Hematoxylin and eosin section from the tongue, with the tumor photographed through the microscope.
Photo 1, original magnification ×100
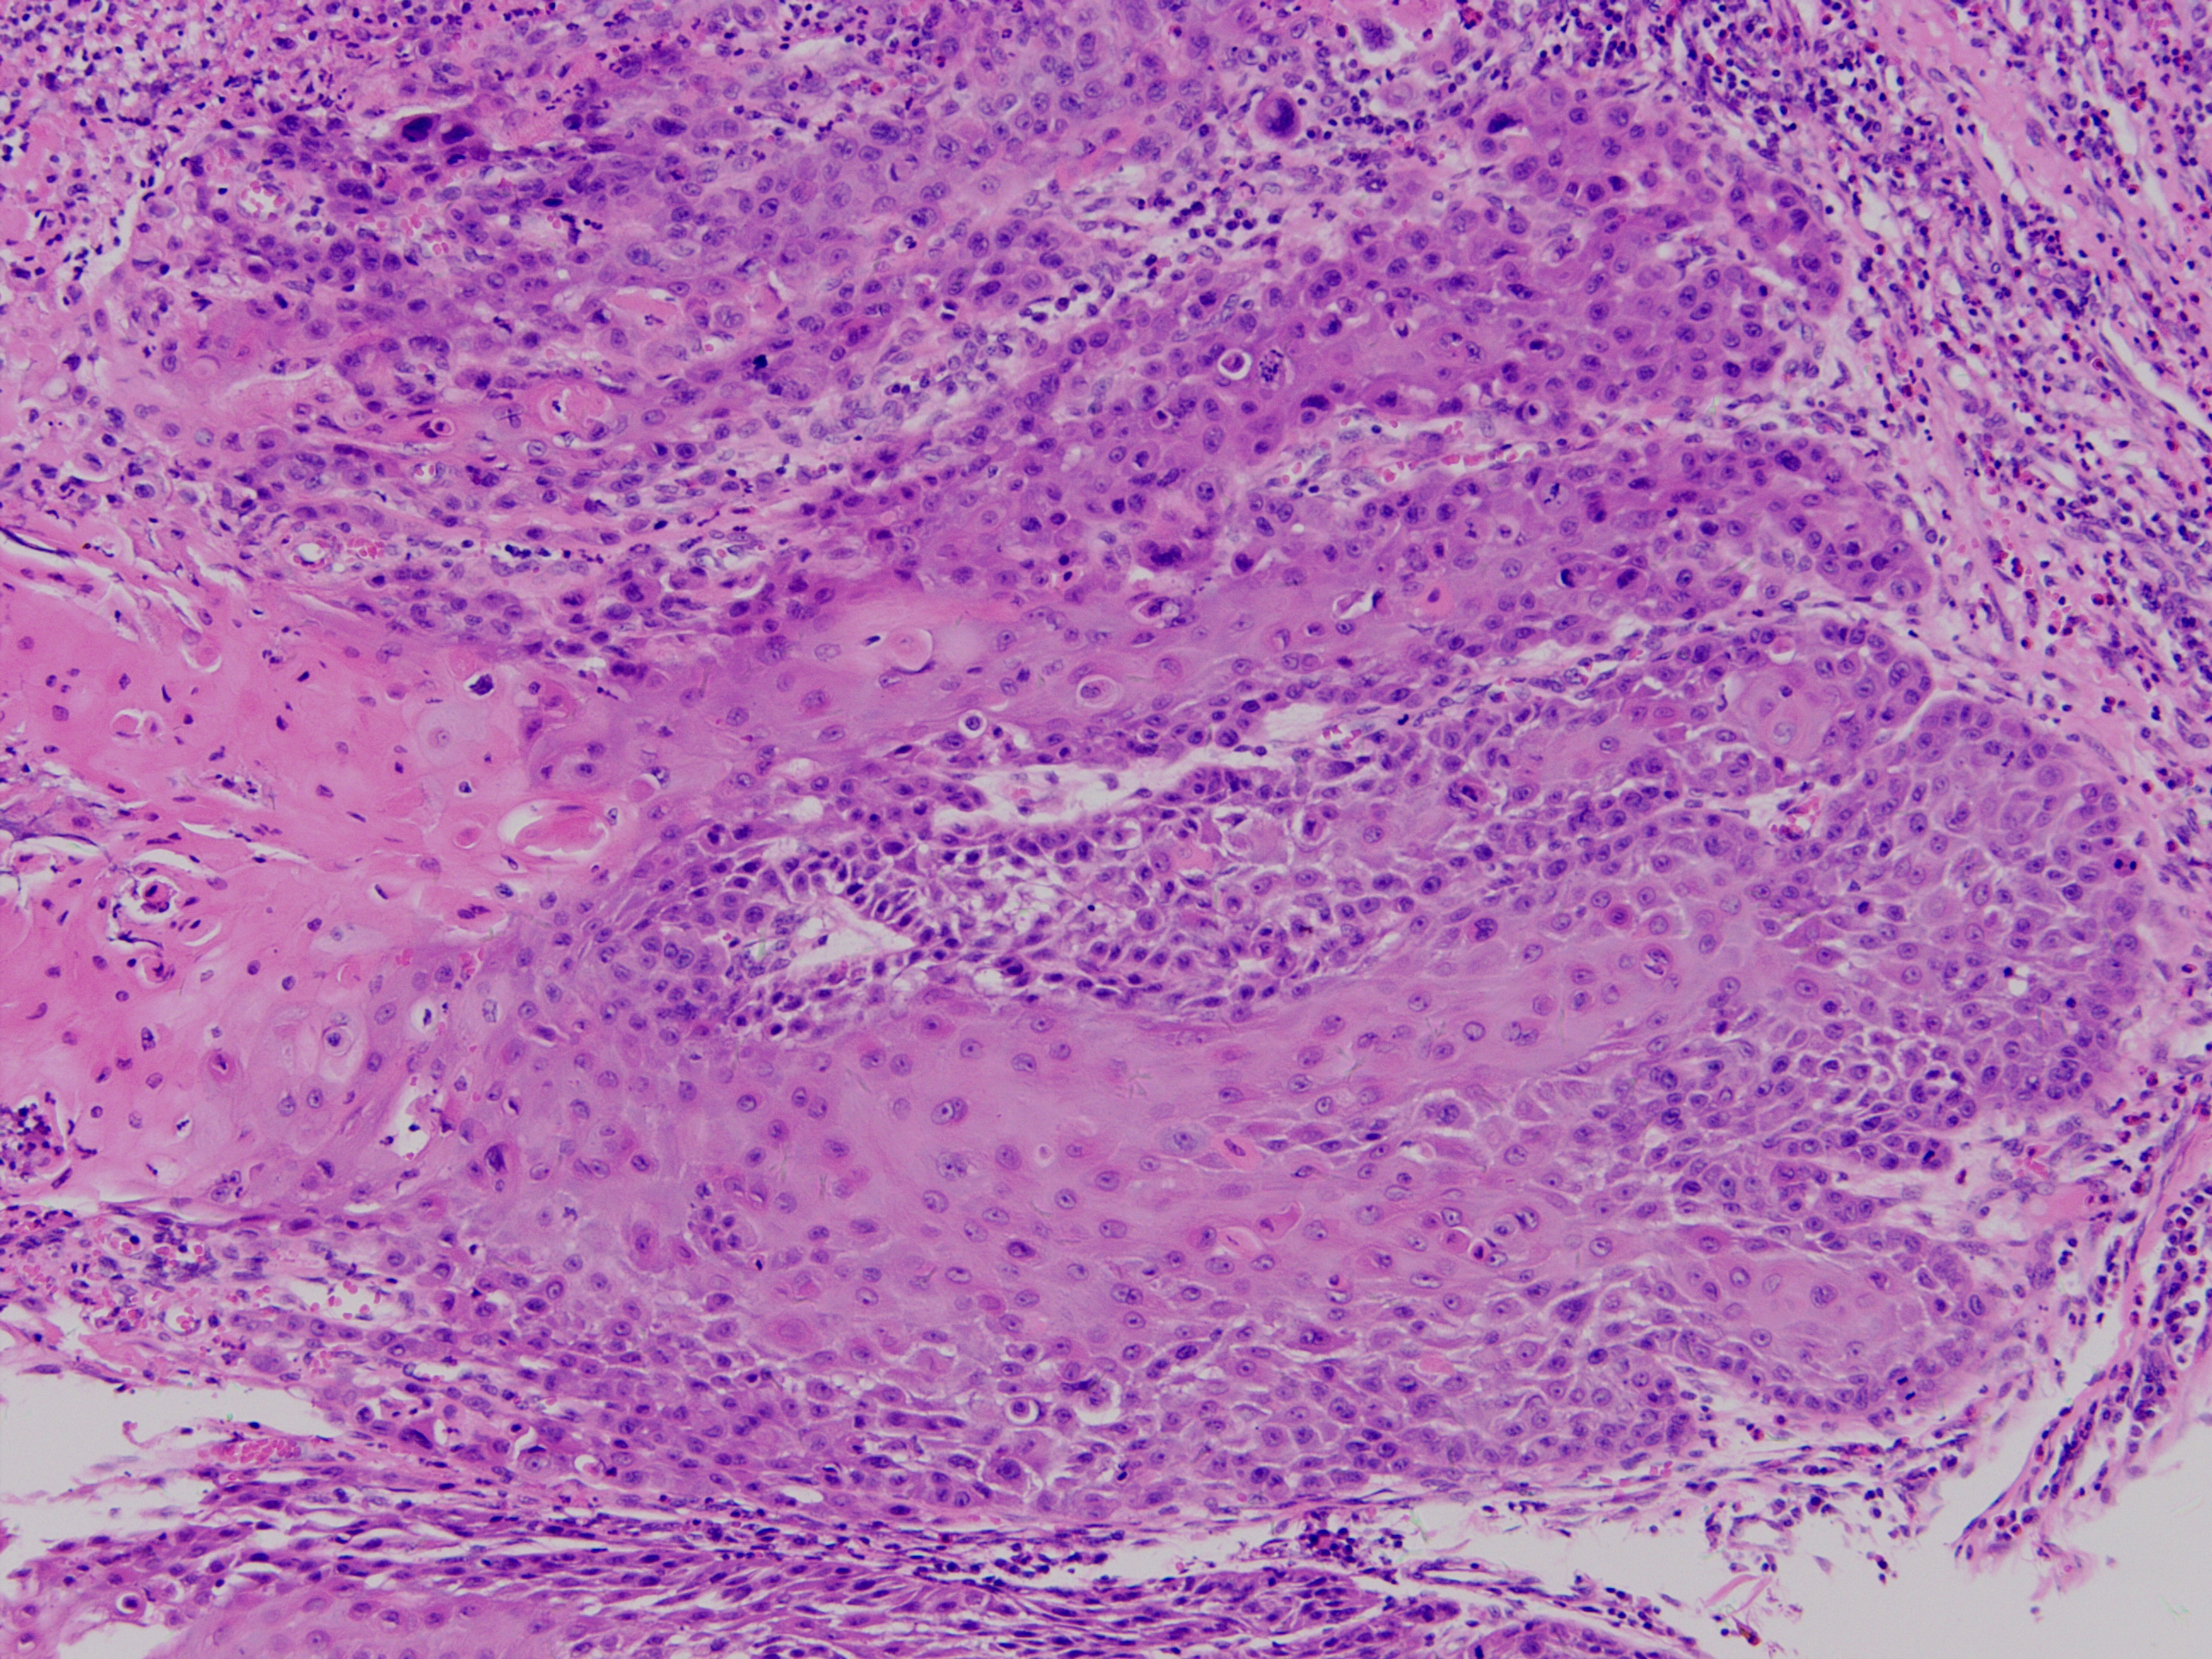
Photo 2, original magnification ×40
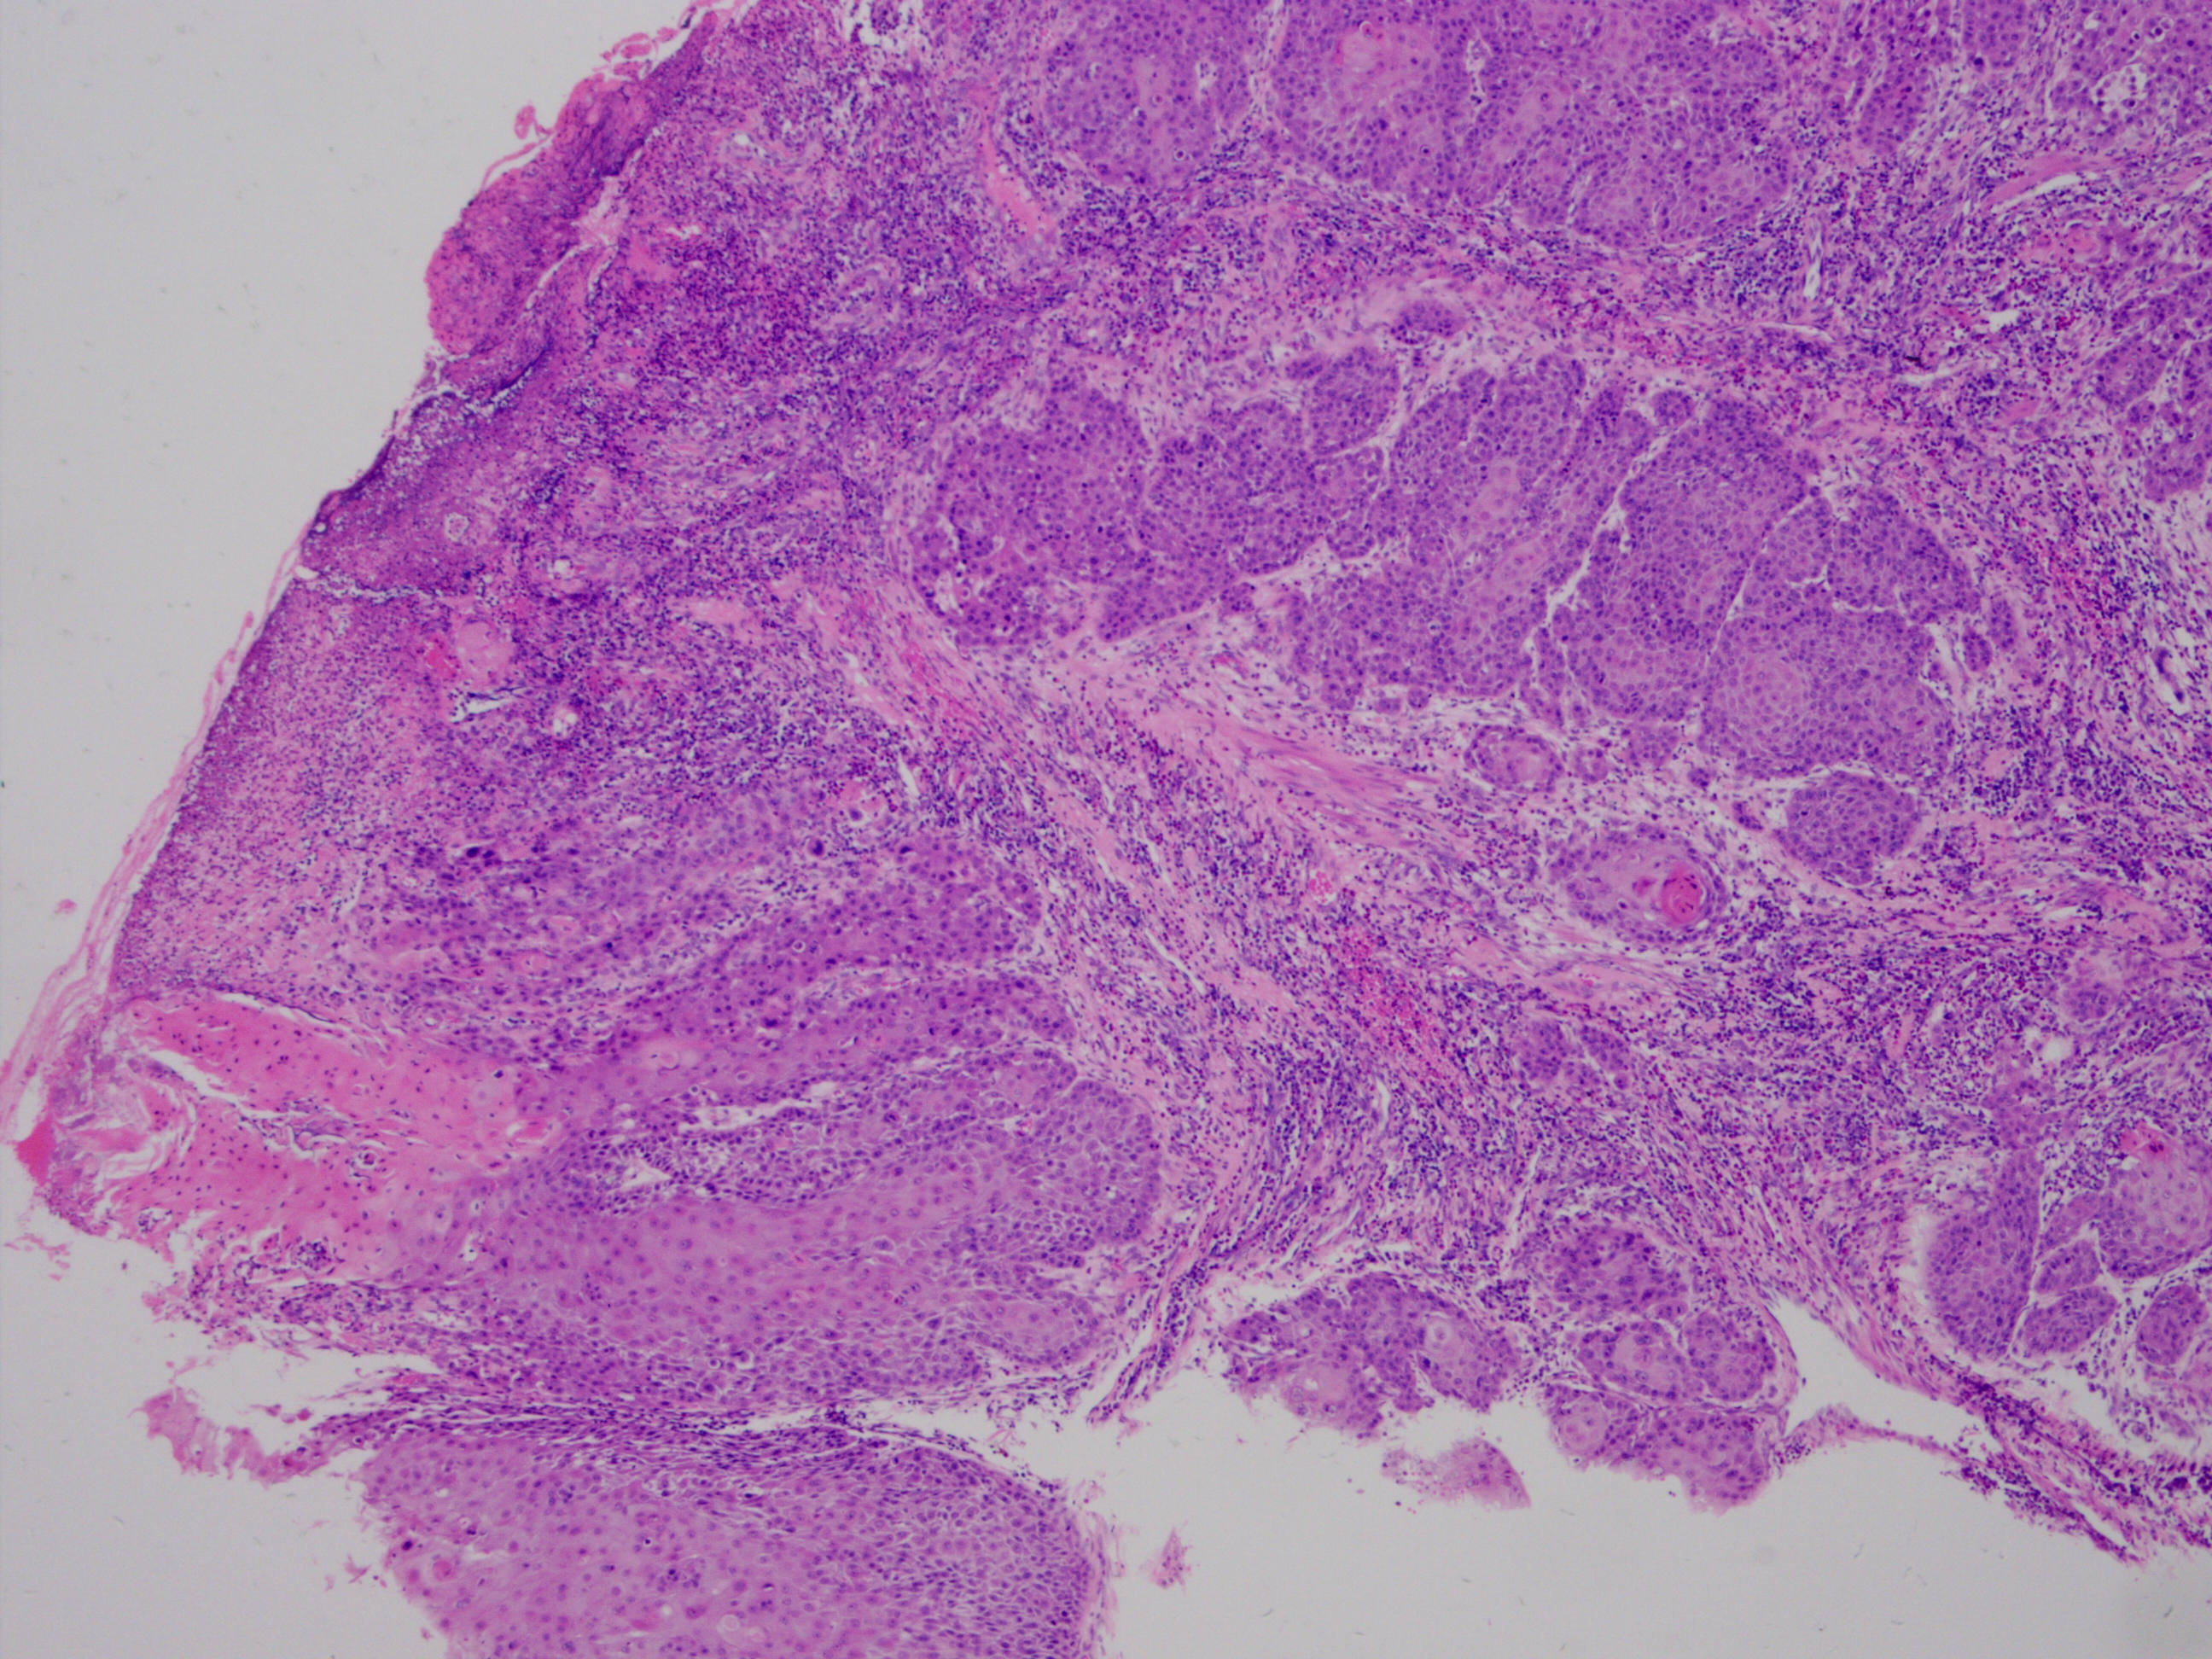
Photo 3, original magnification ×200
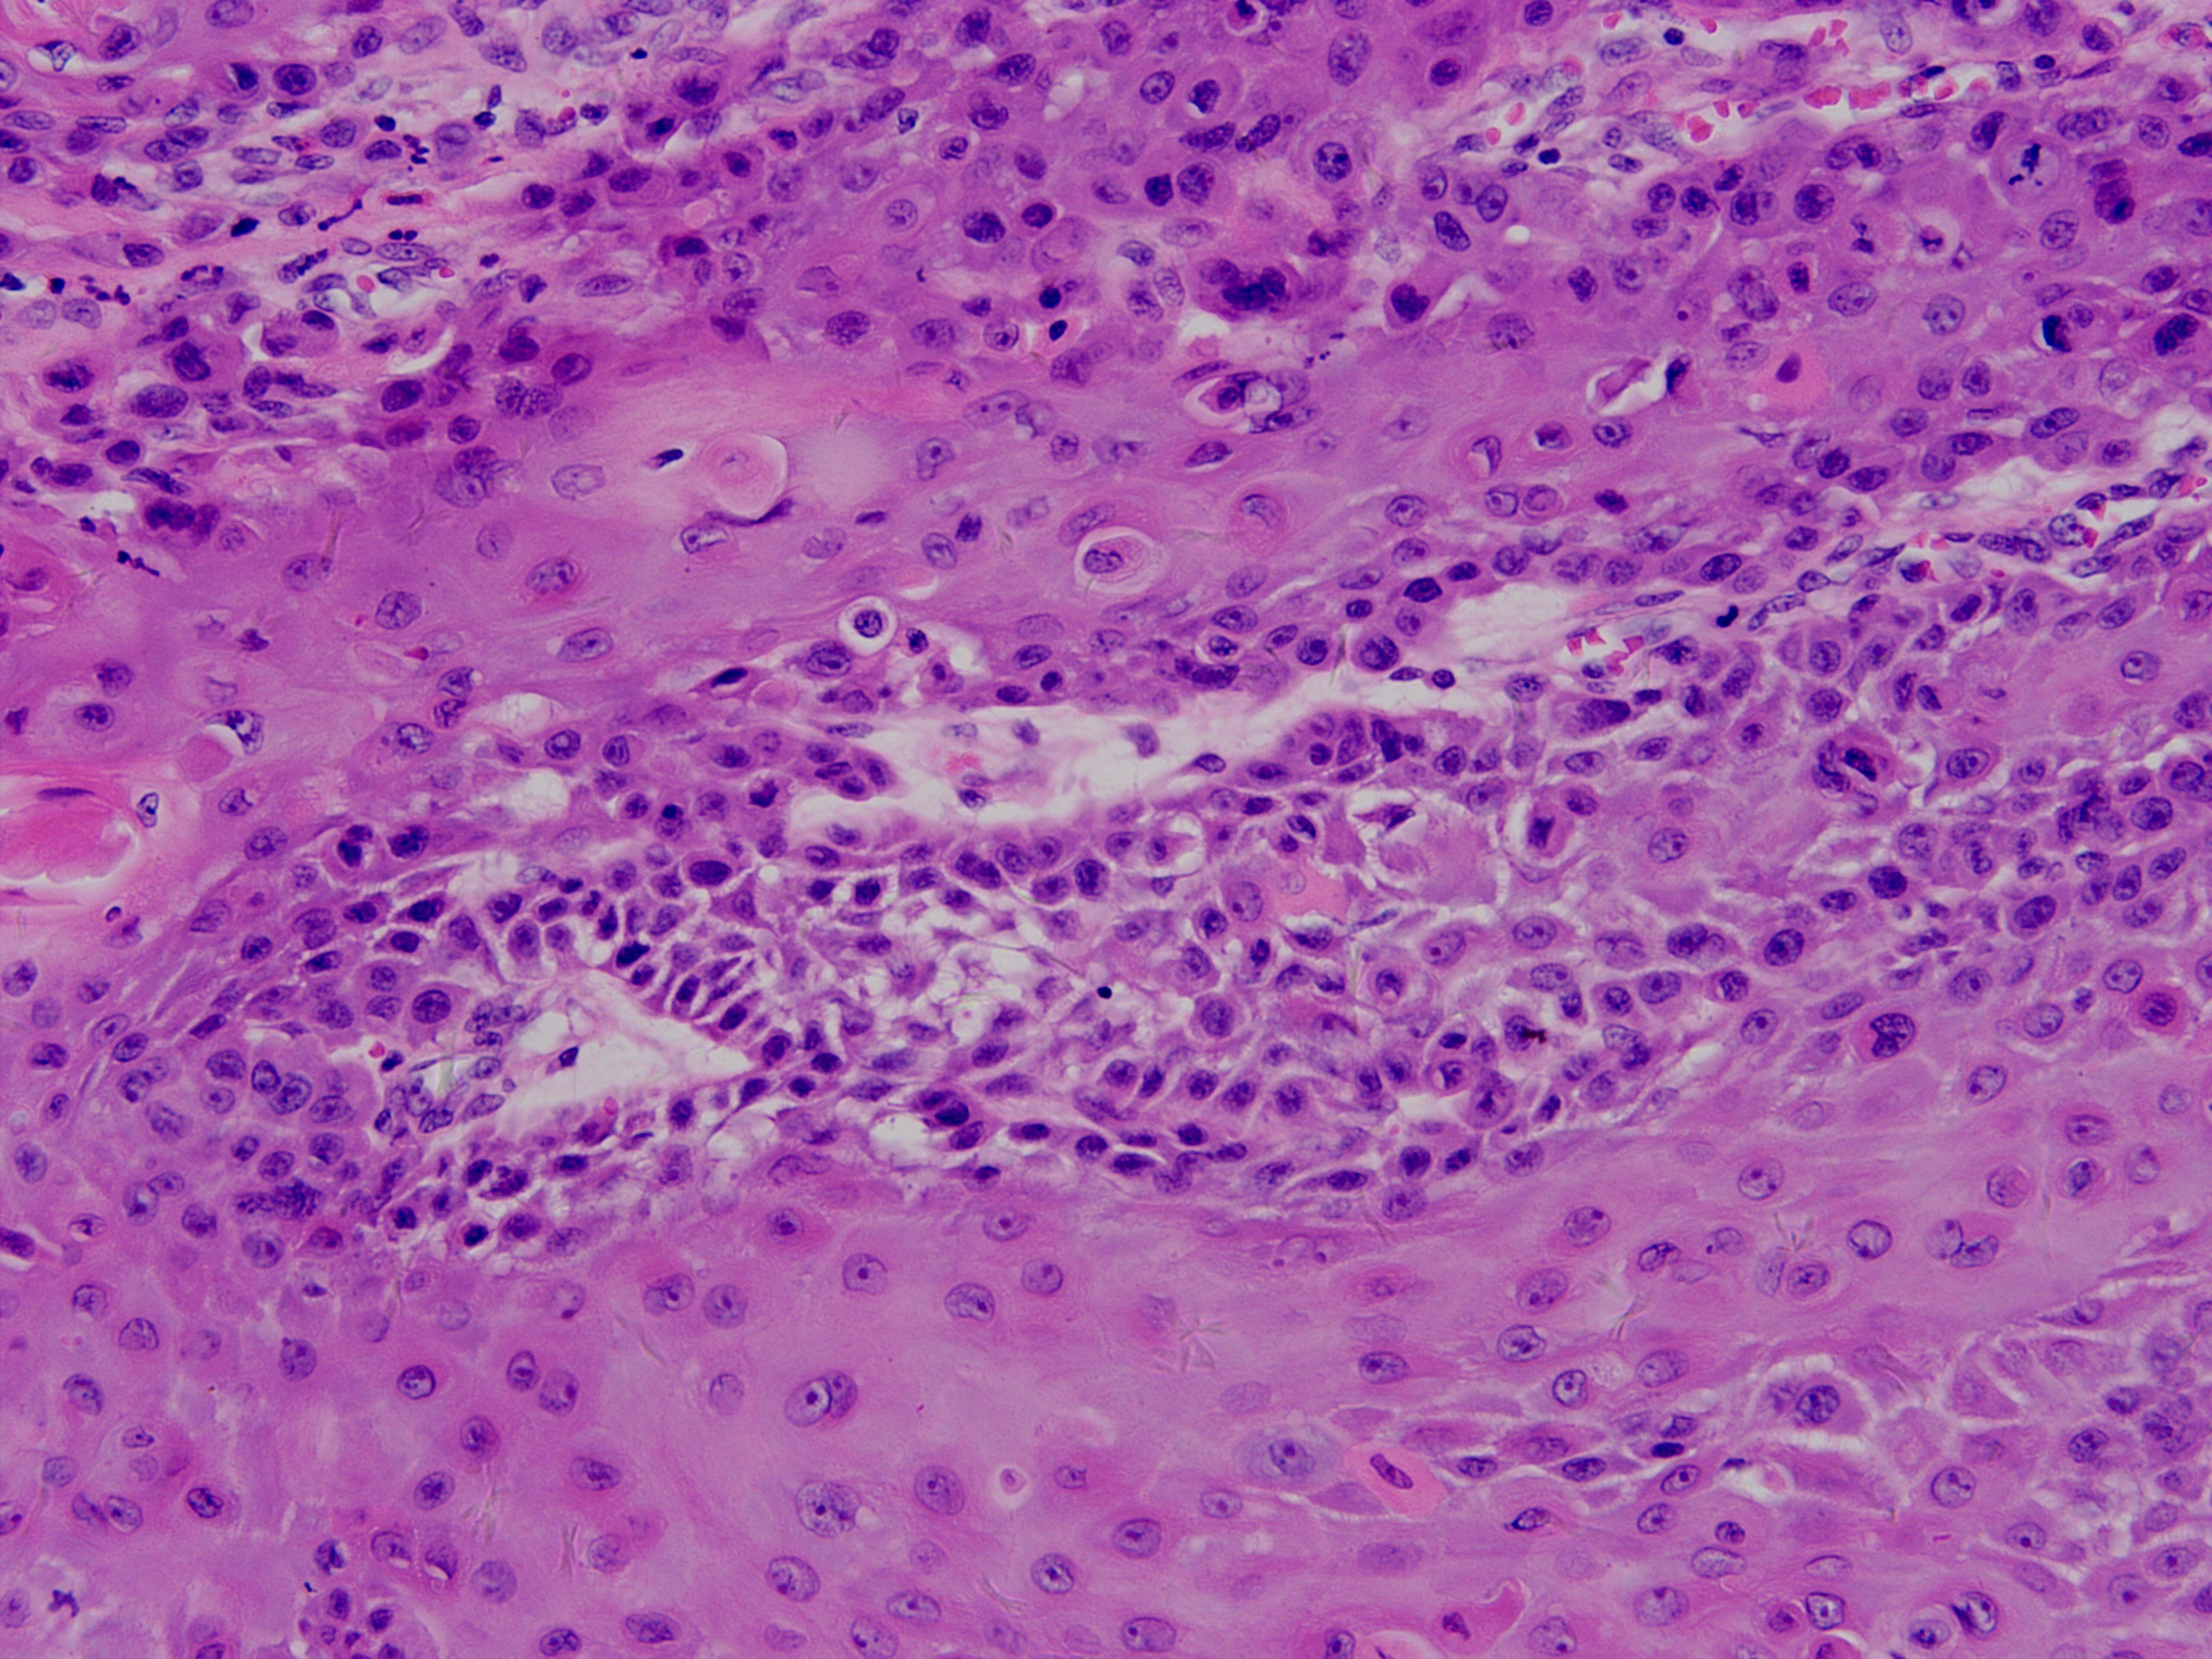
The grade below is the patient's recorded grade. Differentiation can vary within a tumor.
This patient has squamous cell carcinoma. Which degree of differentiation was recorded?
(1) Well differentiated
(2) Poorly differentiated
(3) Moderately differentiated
Well differentiated (option 1).